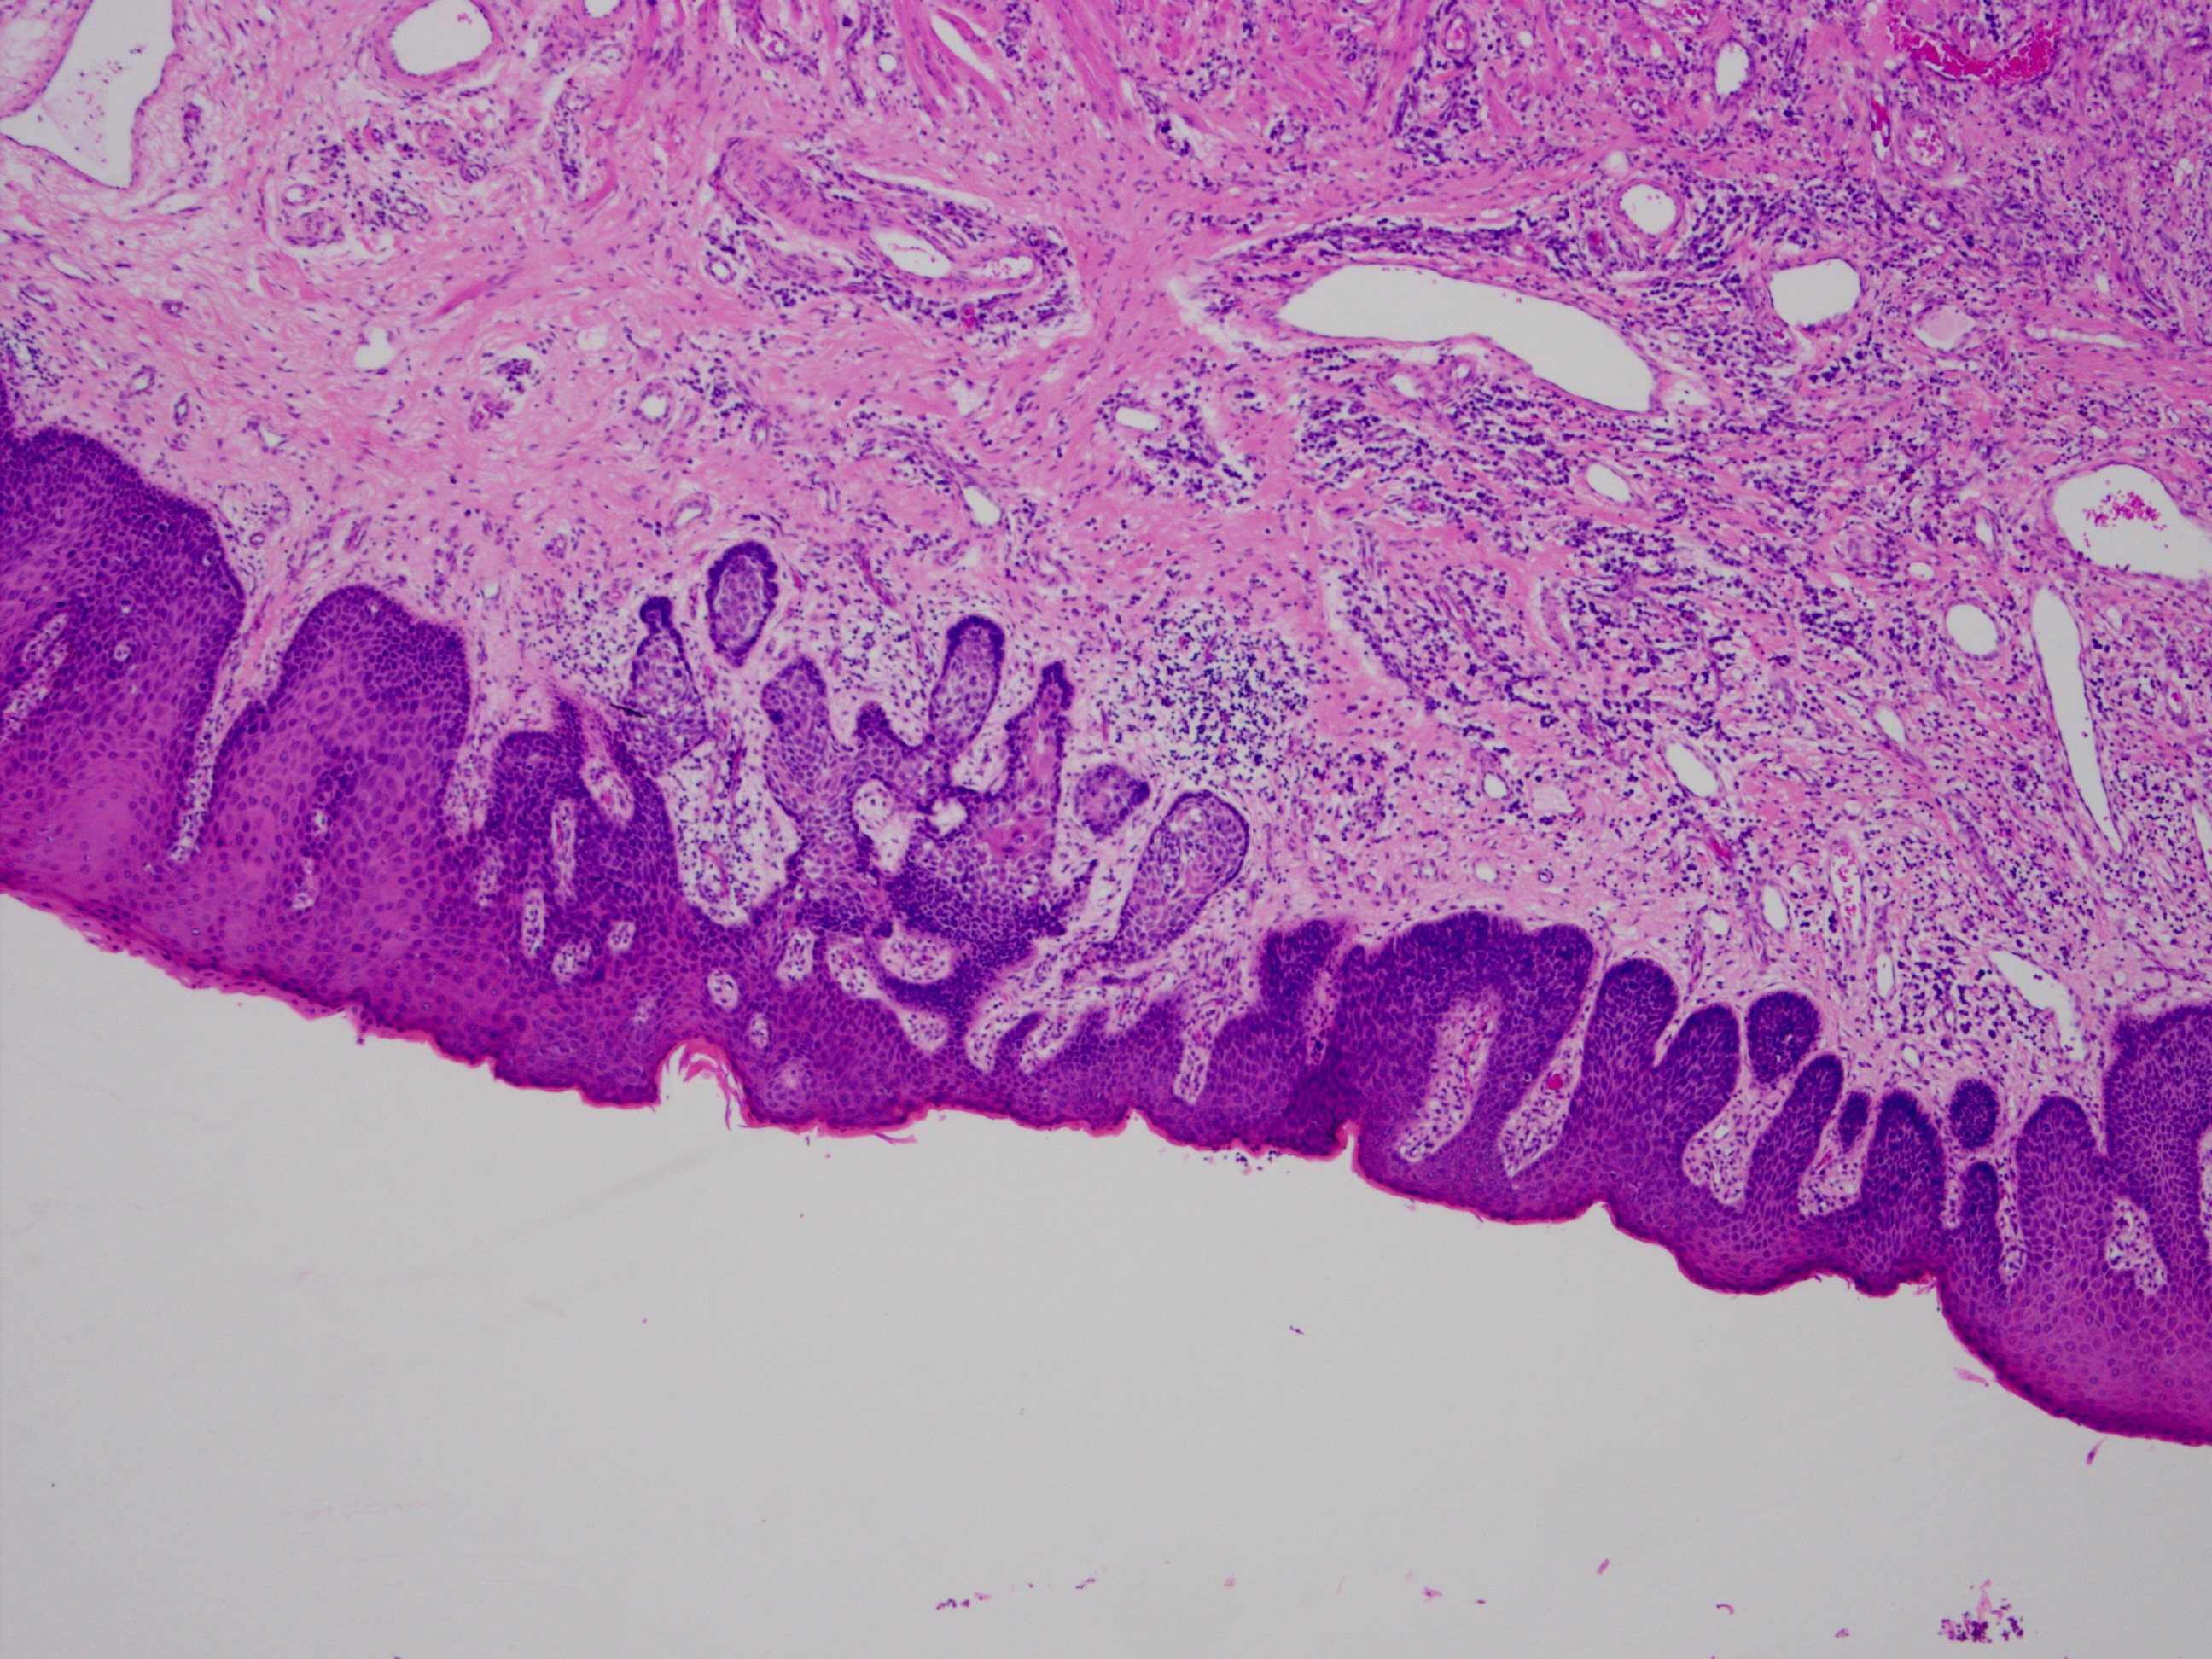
(H&E, ×40)
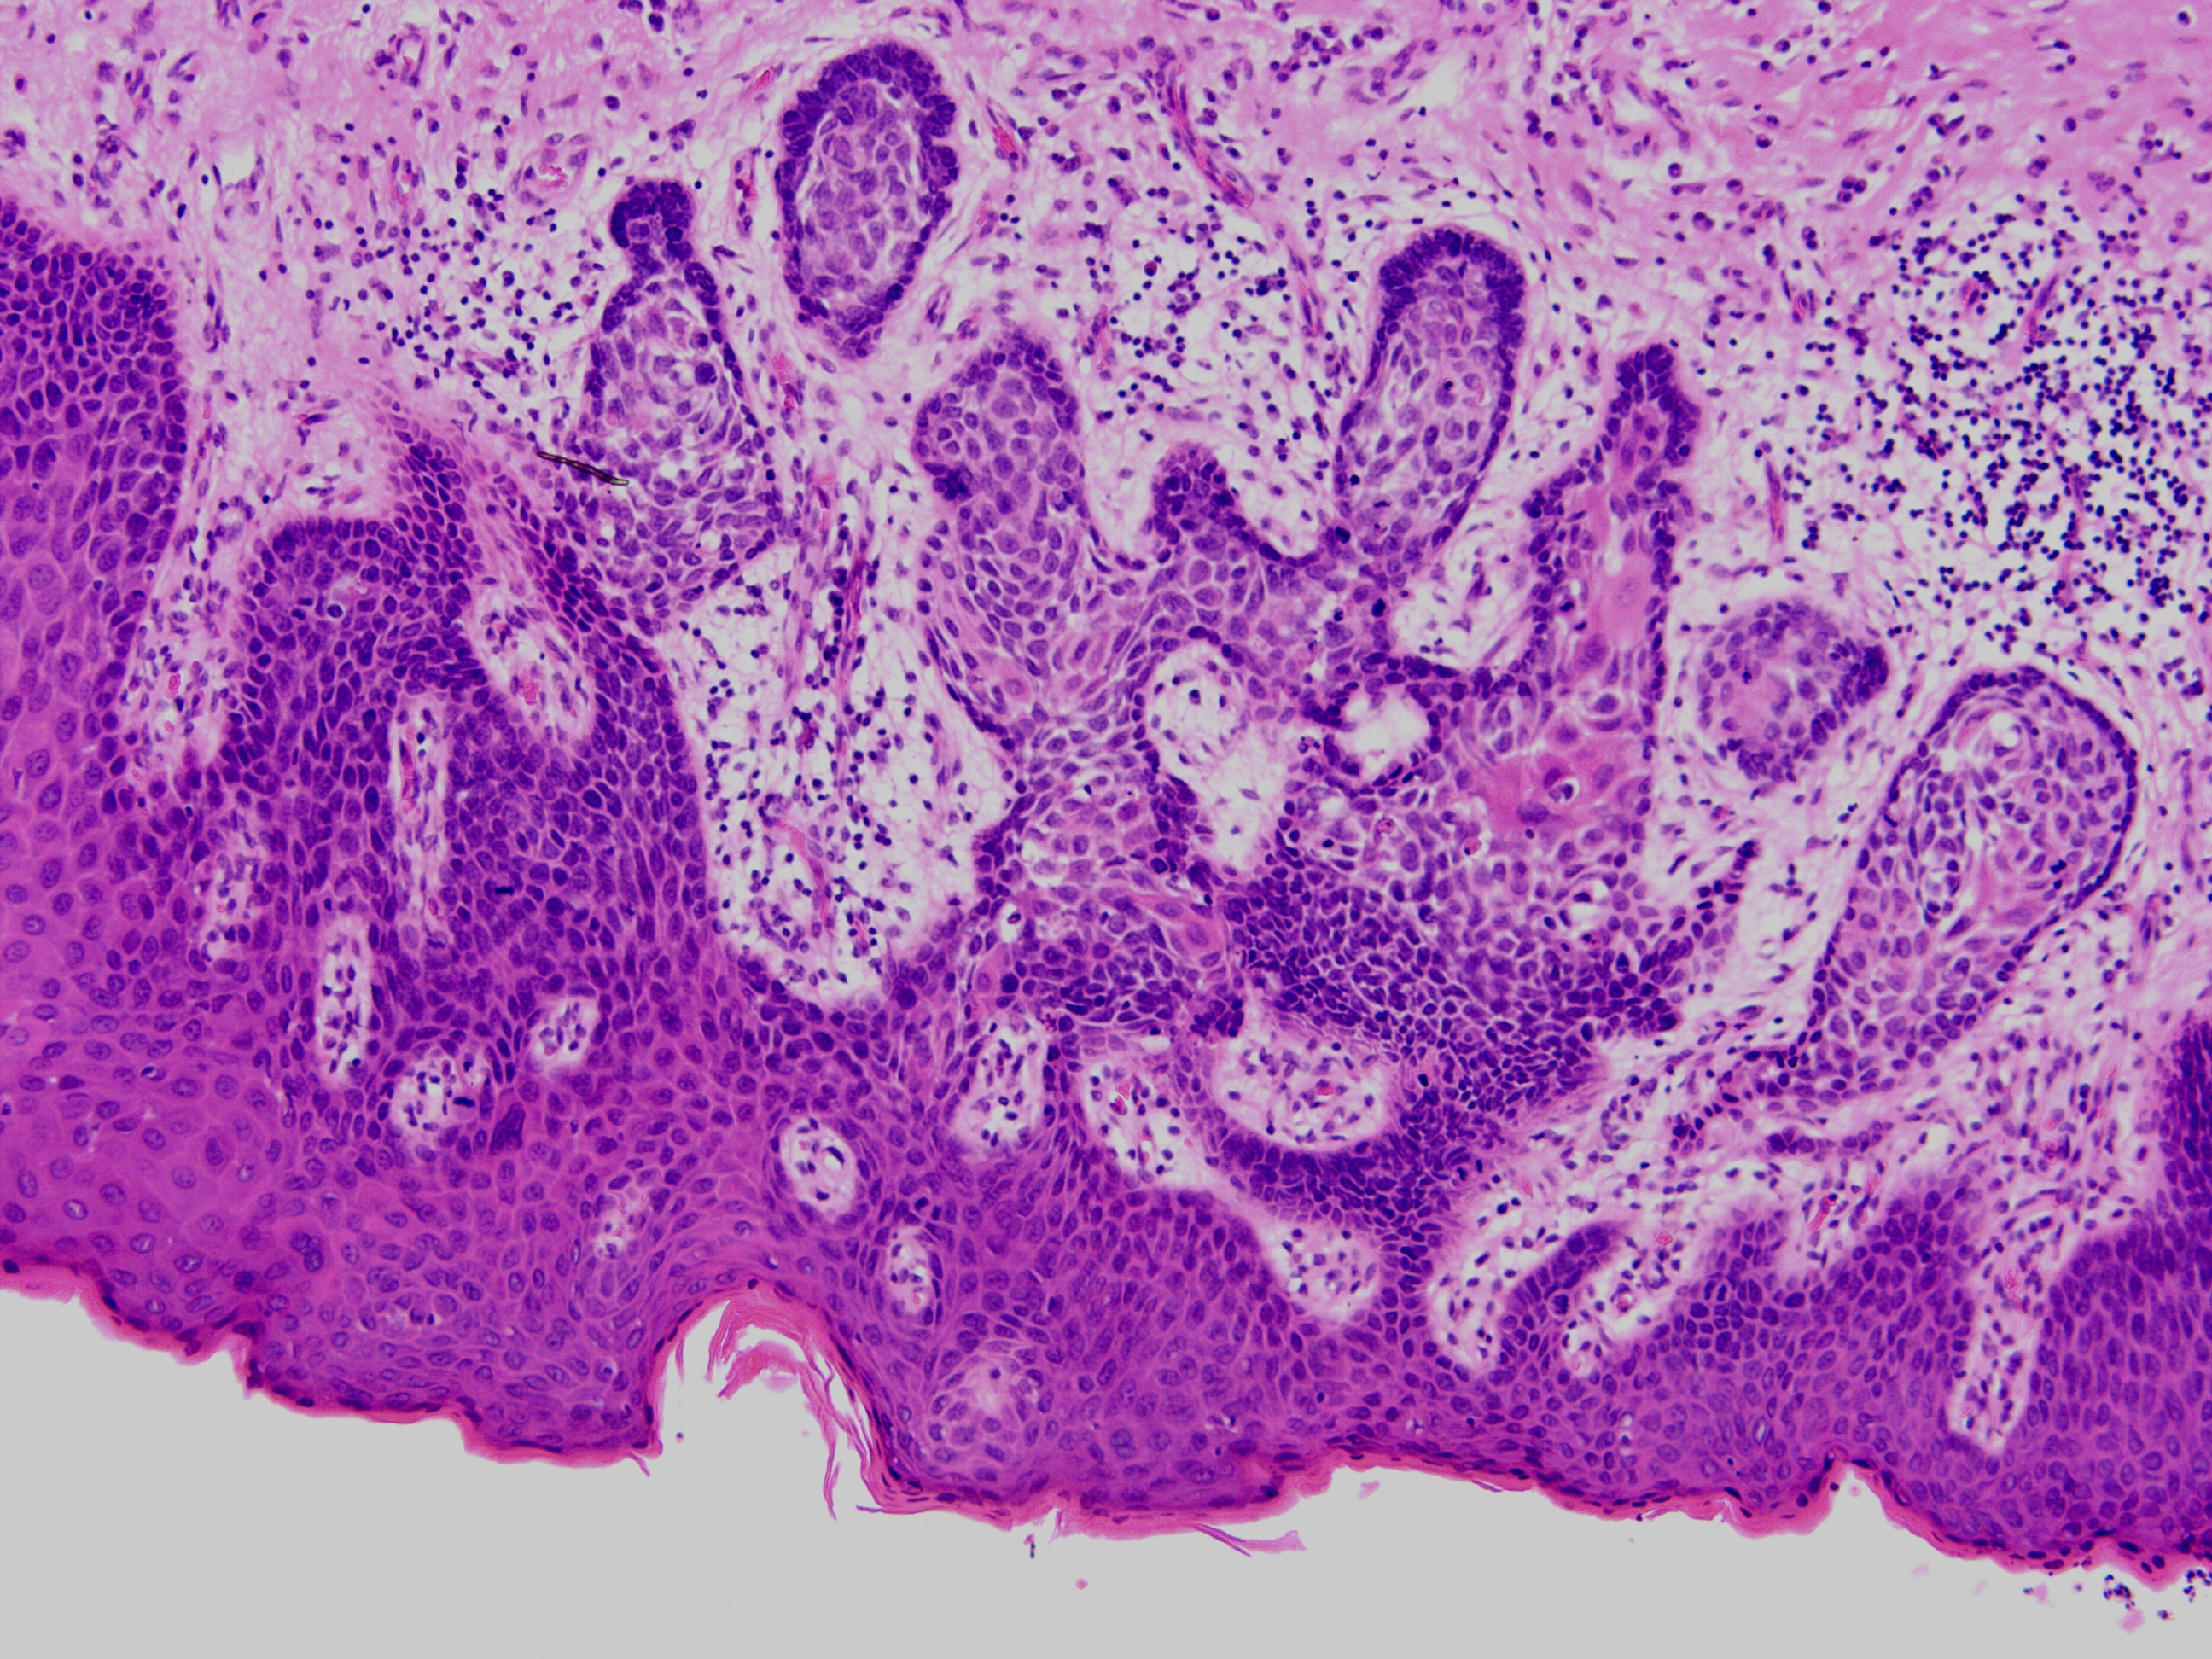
(H&E, ×100)
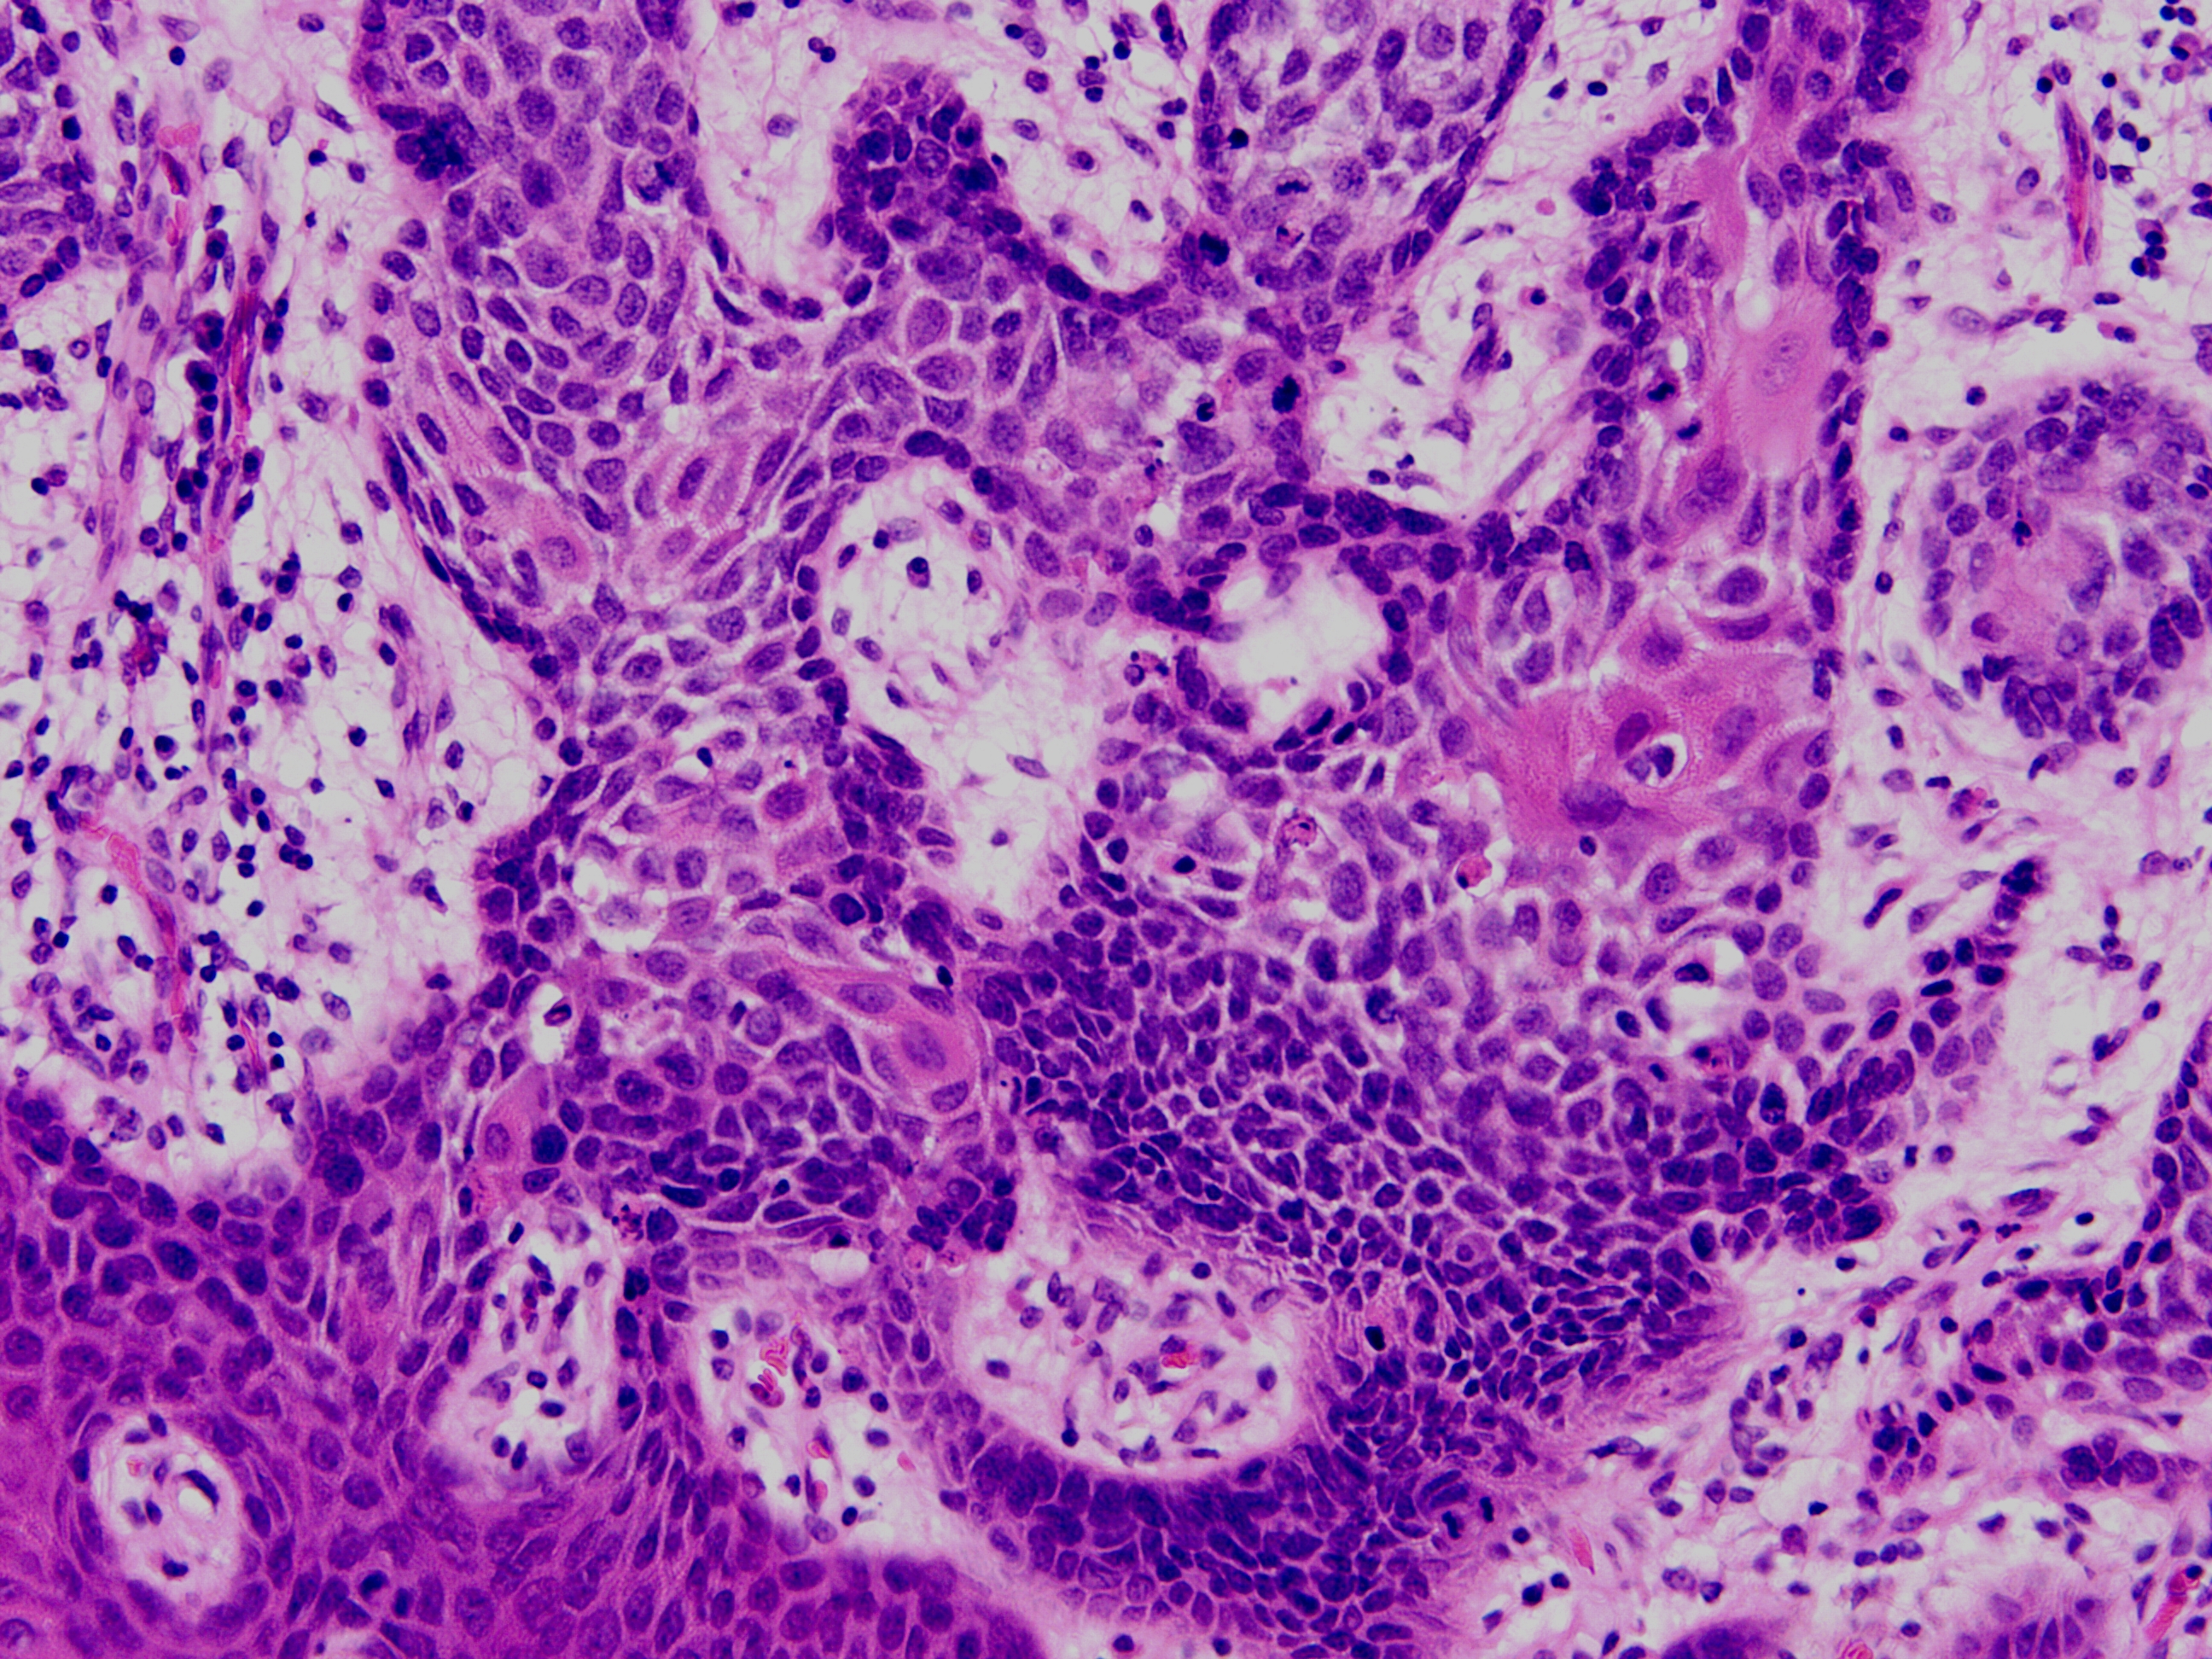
(H&E, ×200)
Three views of one area: a lesion removed from the tongue, stained with H&E, showing the tumor.
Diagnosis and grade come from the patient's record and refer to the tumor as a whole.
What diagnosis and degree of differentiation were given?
Well differentiated oral squamous cell carcinoma.